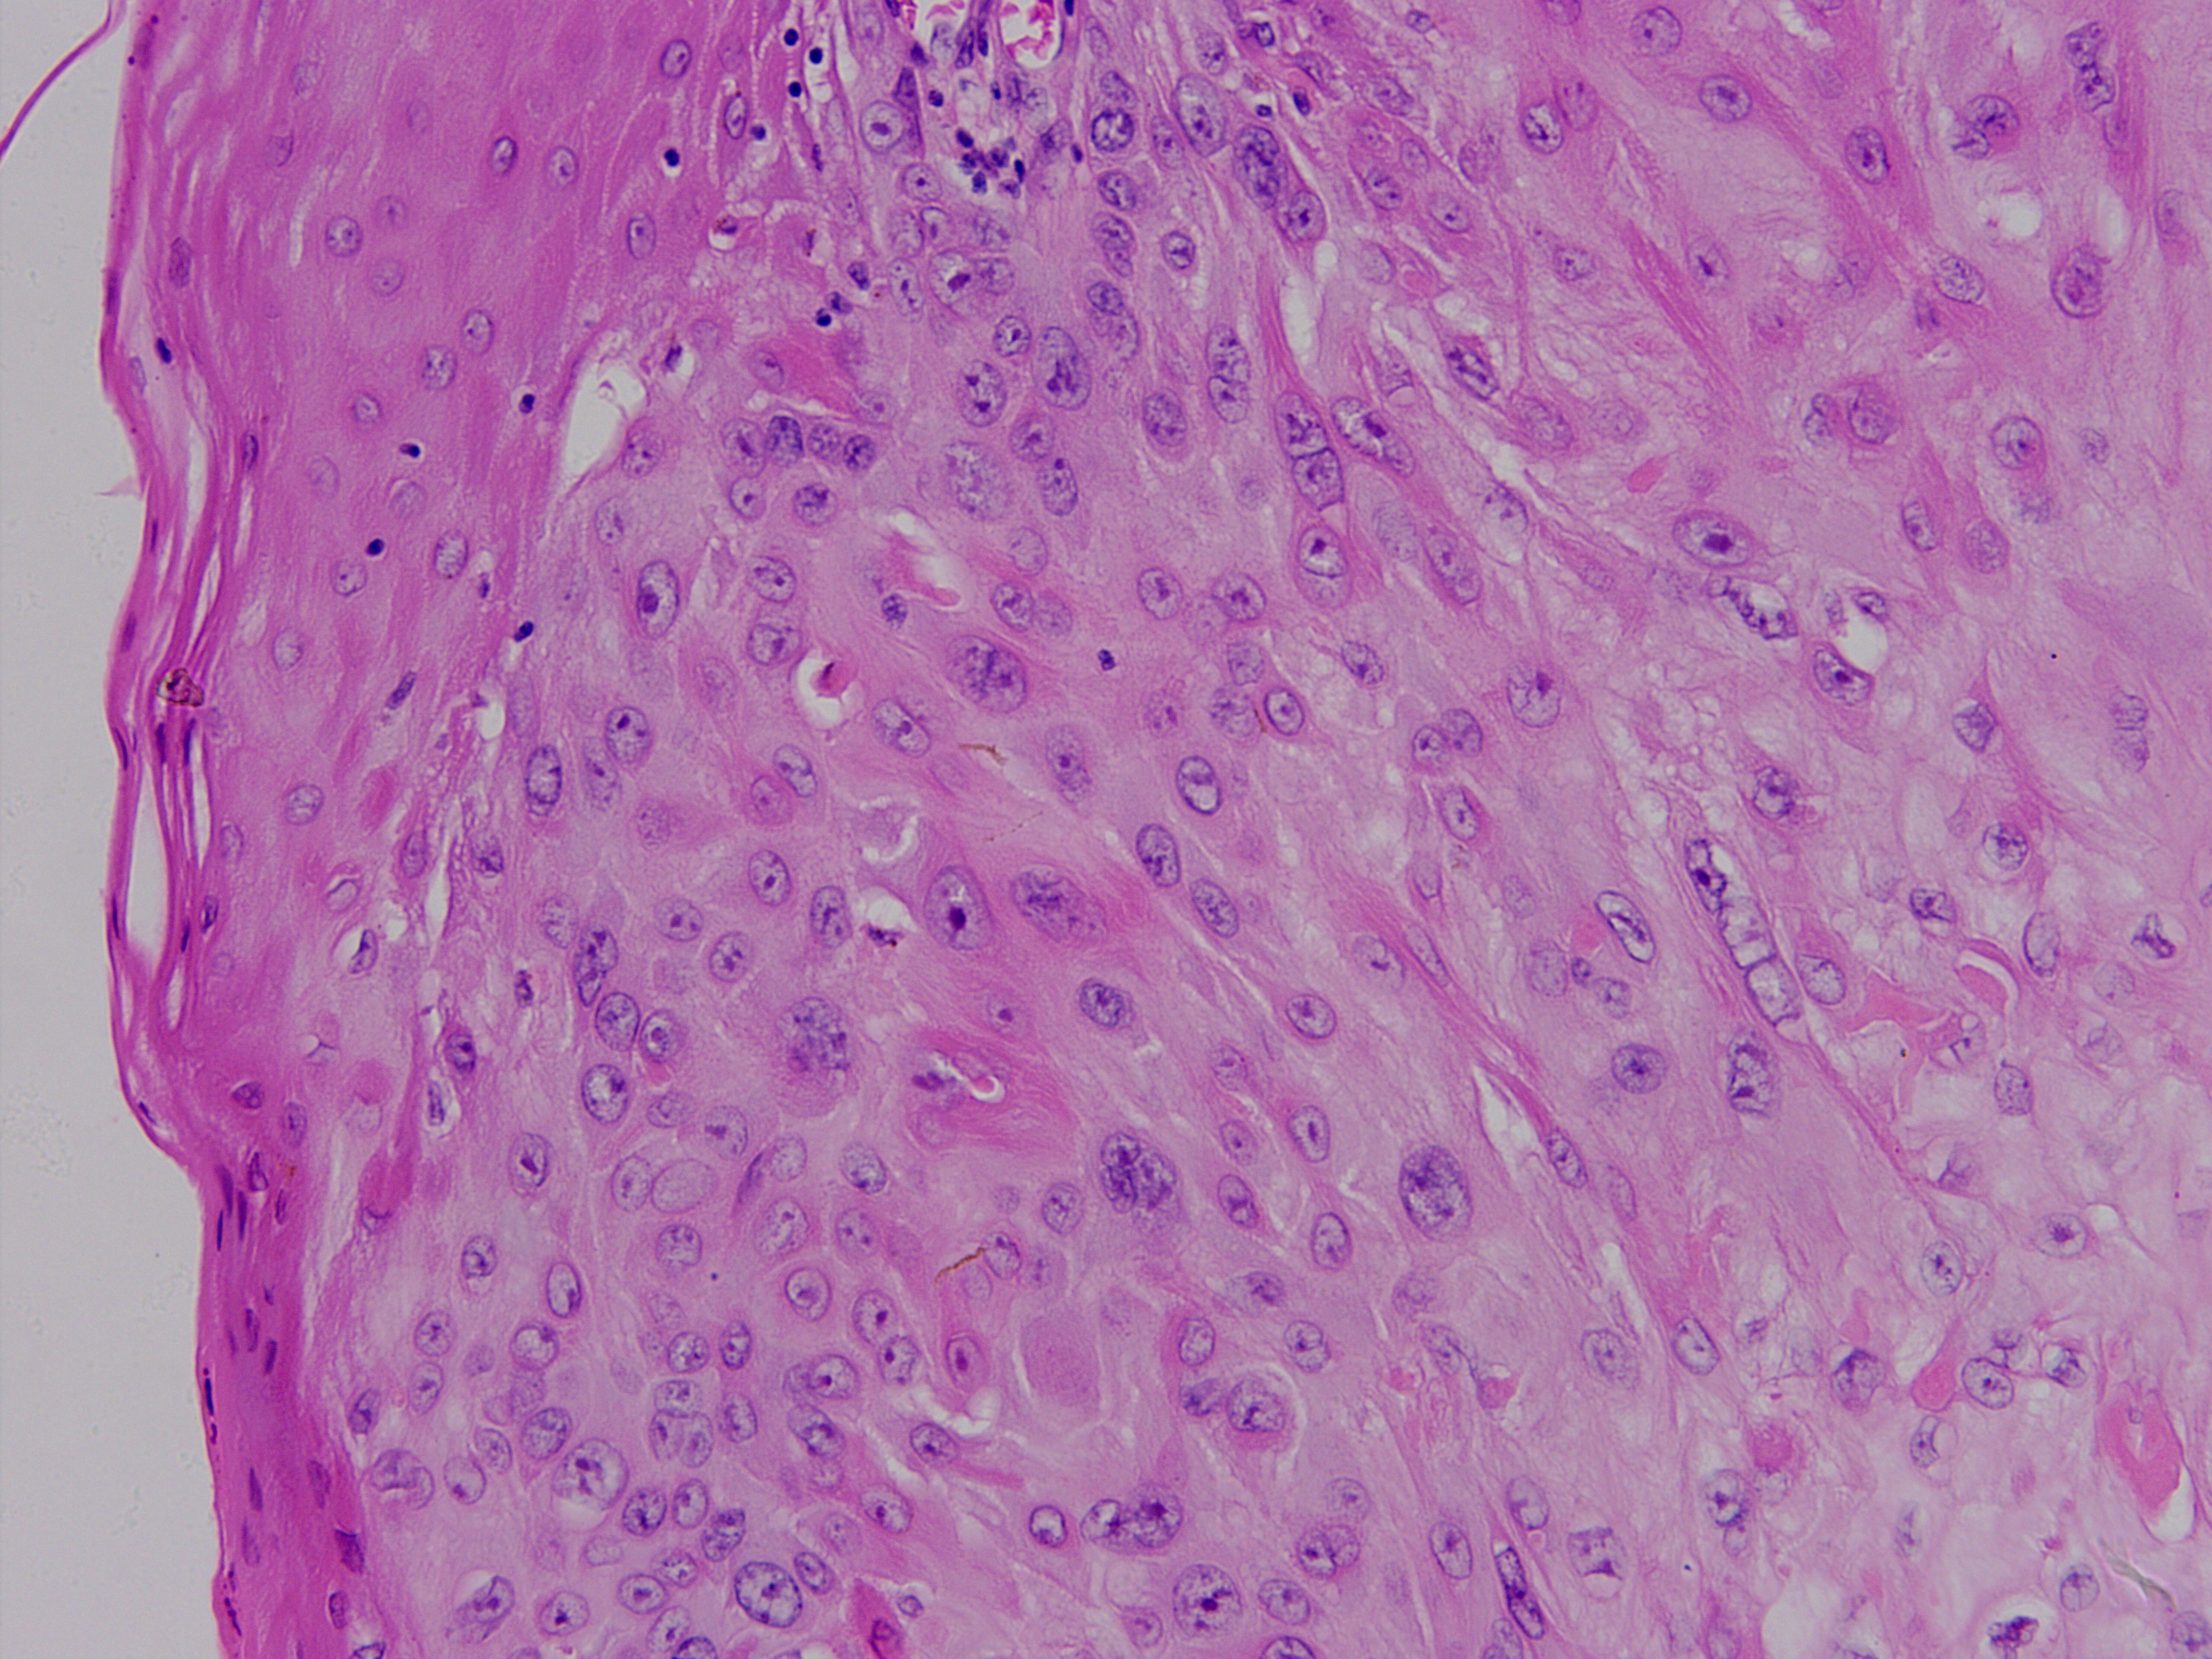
Figure 1. H&E, original magnification x200.
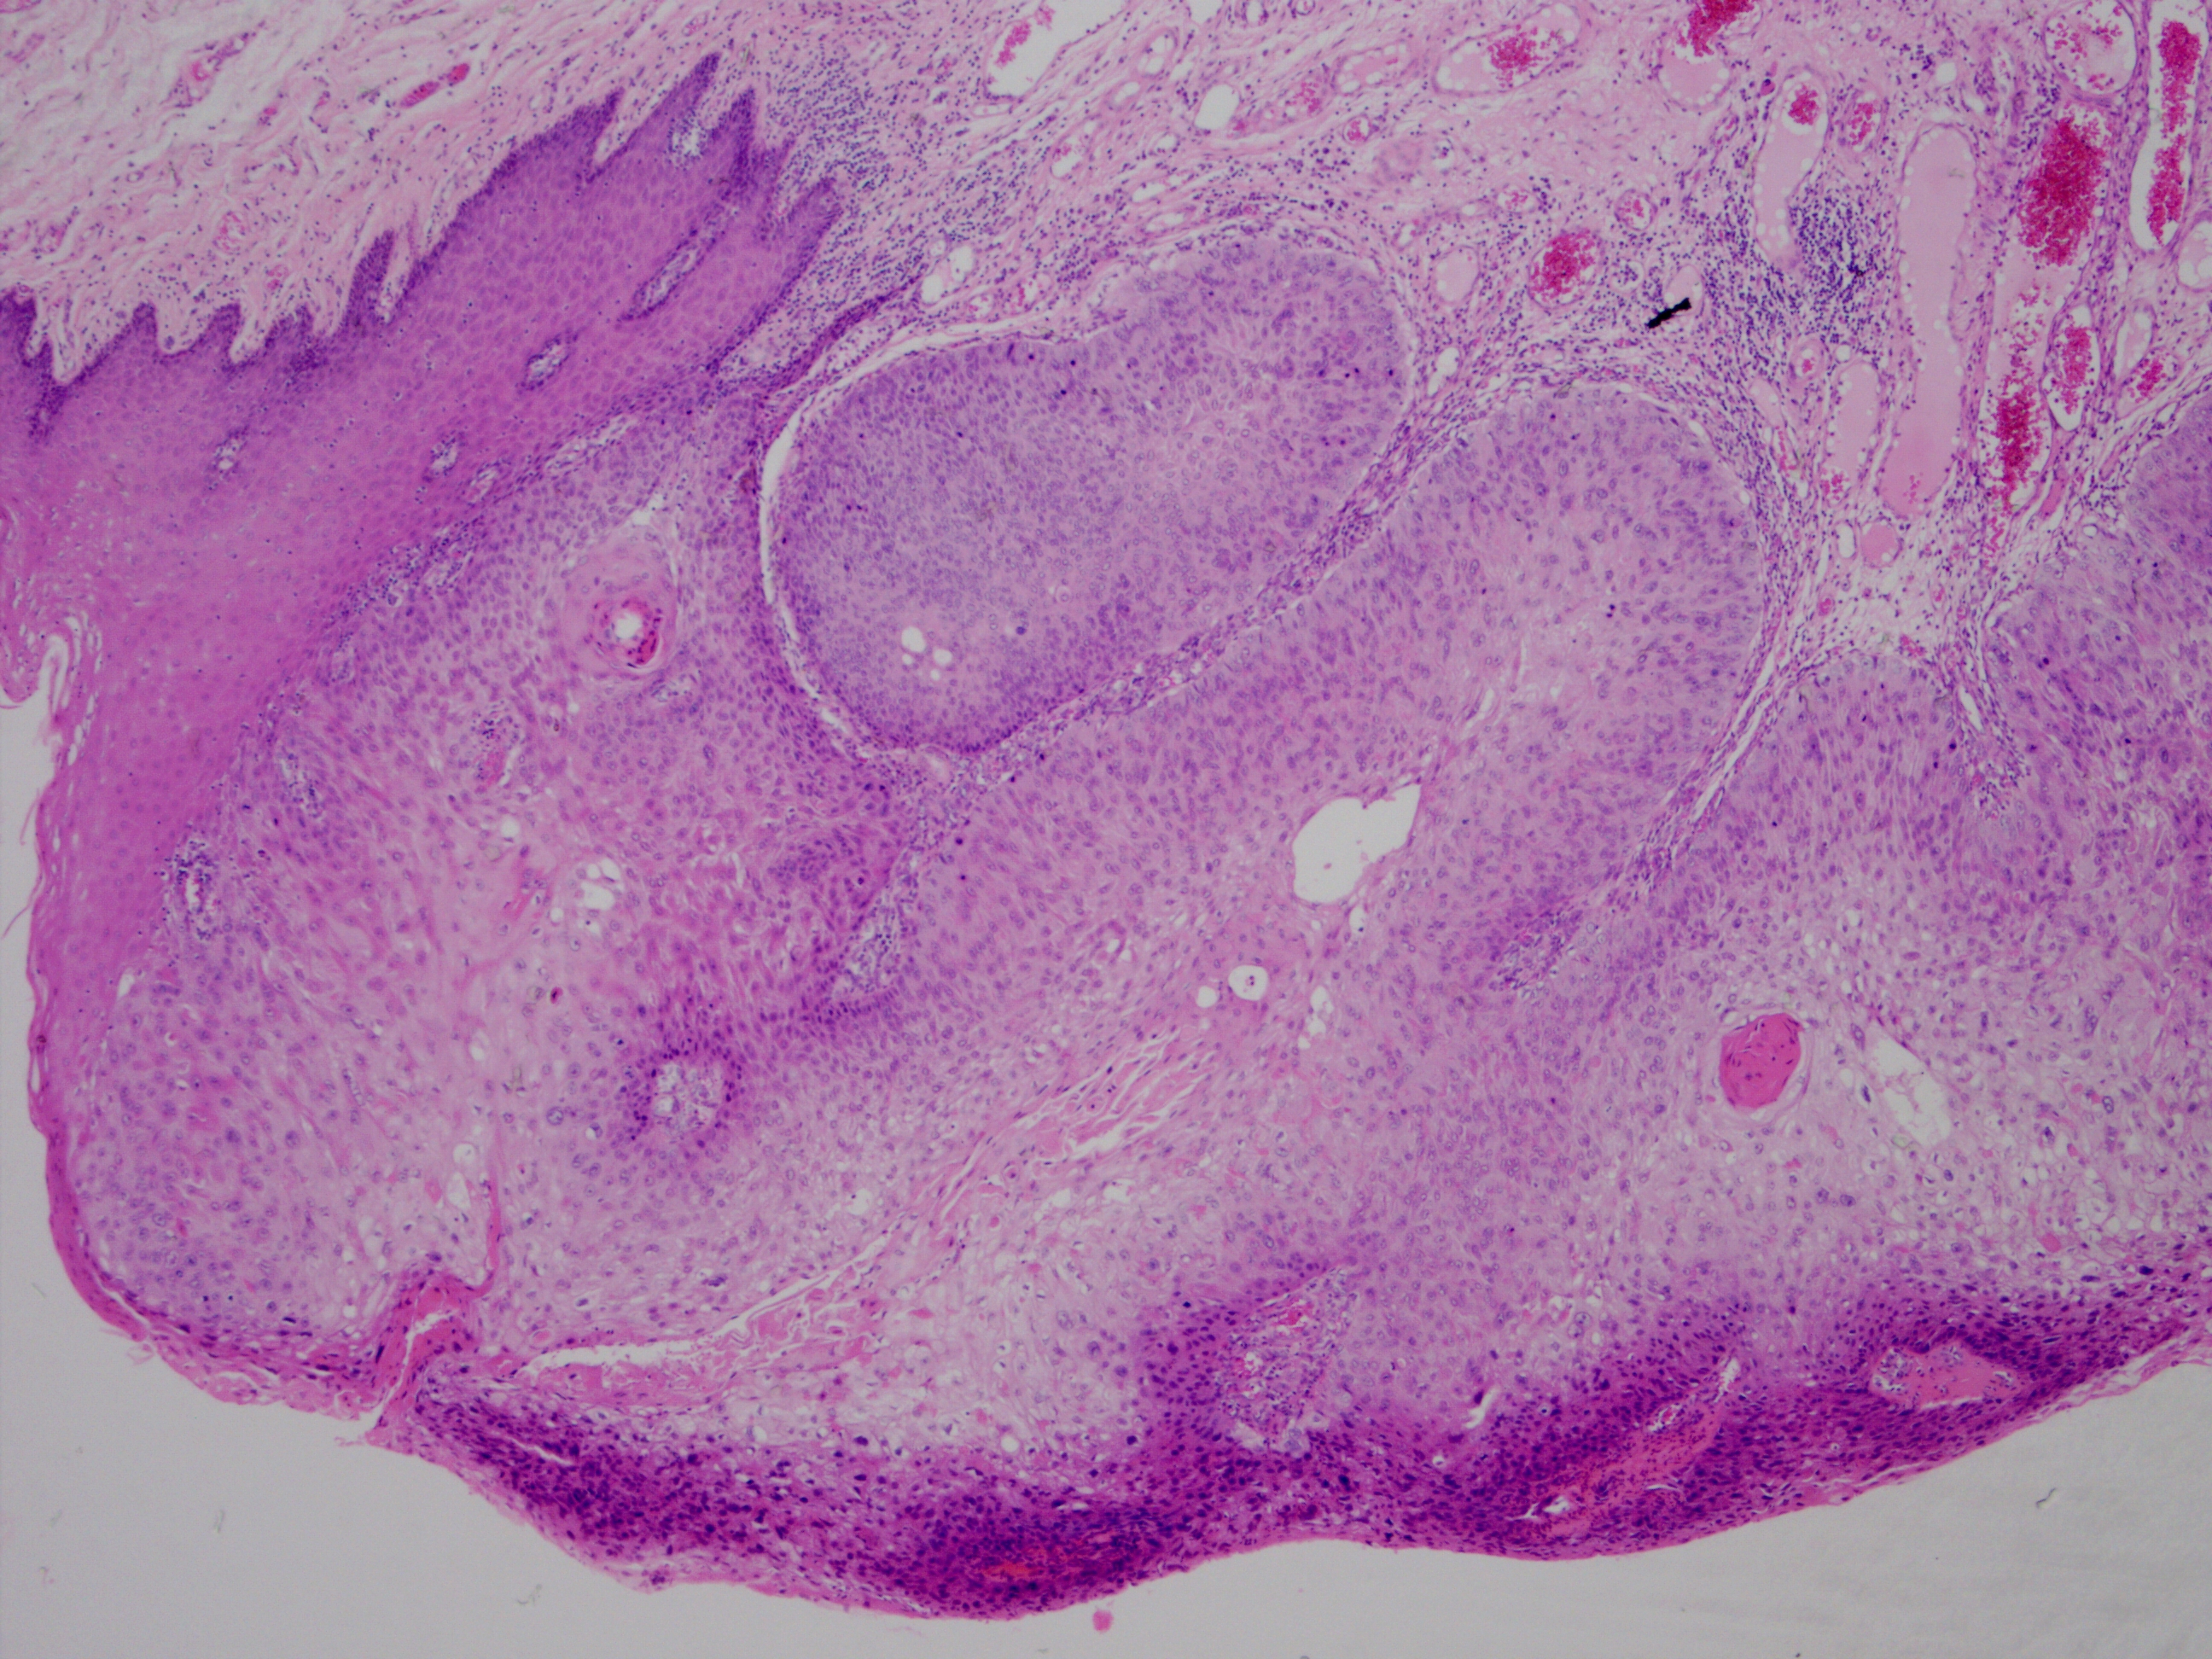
Figure 2. H&E, original magnification x40.
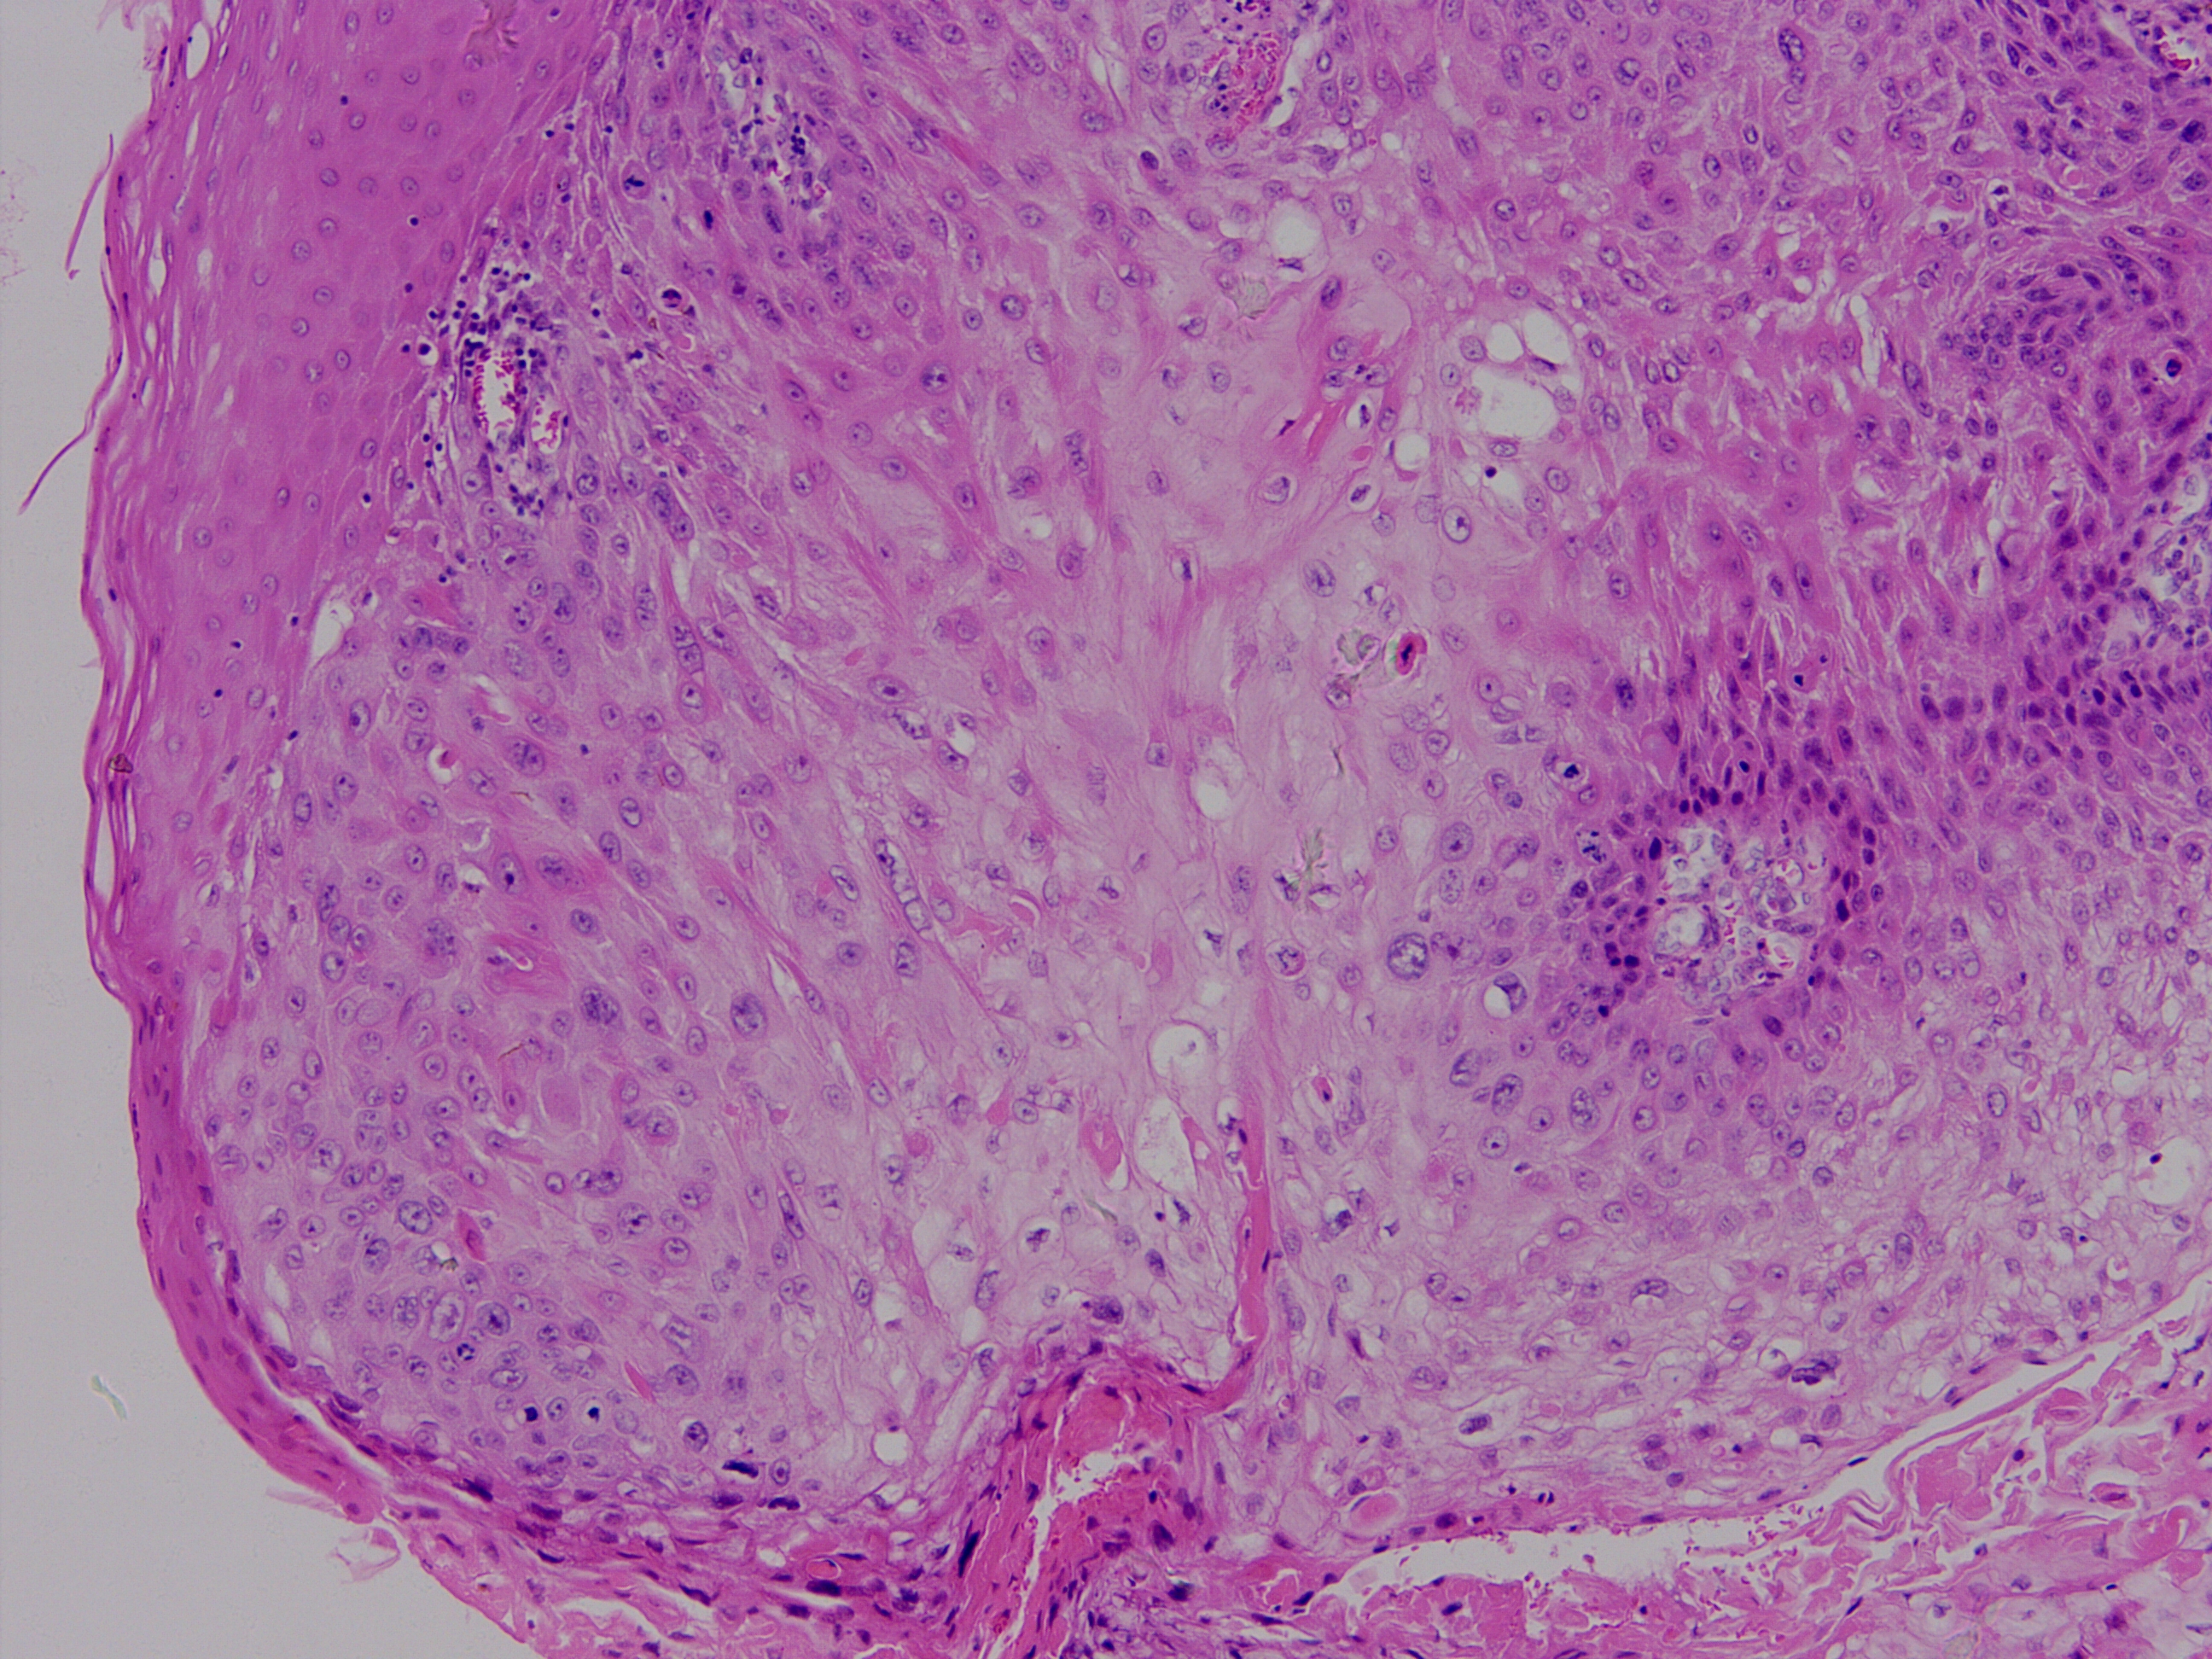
Figure 3. H&E, original magnification x100.
H&E-stained tissue from a patient who had surgery for a lesion of the tongue. The photos show the lesion.
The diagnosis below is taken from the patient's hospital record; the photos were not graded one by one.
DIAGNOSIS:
Well differentiated squamous cell carcinoma (G1).